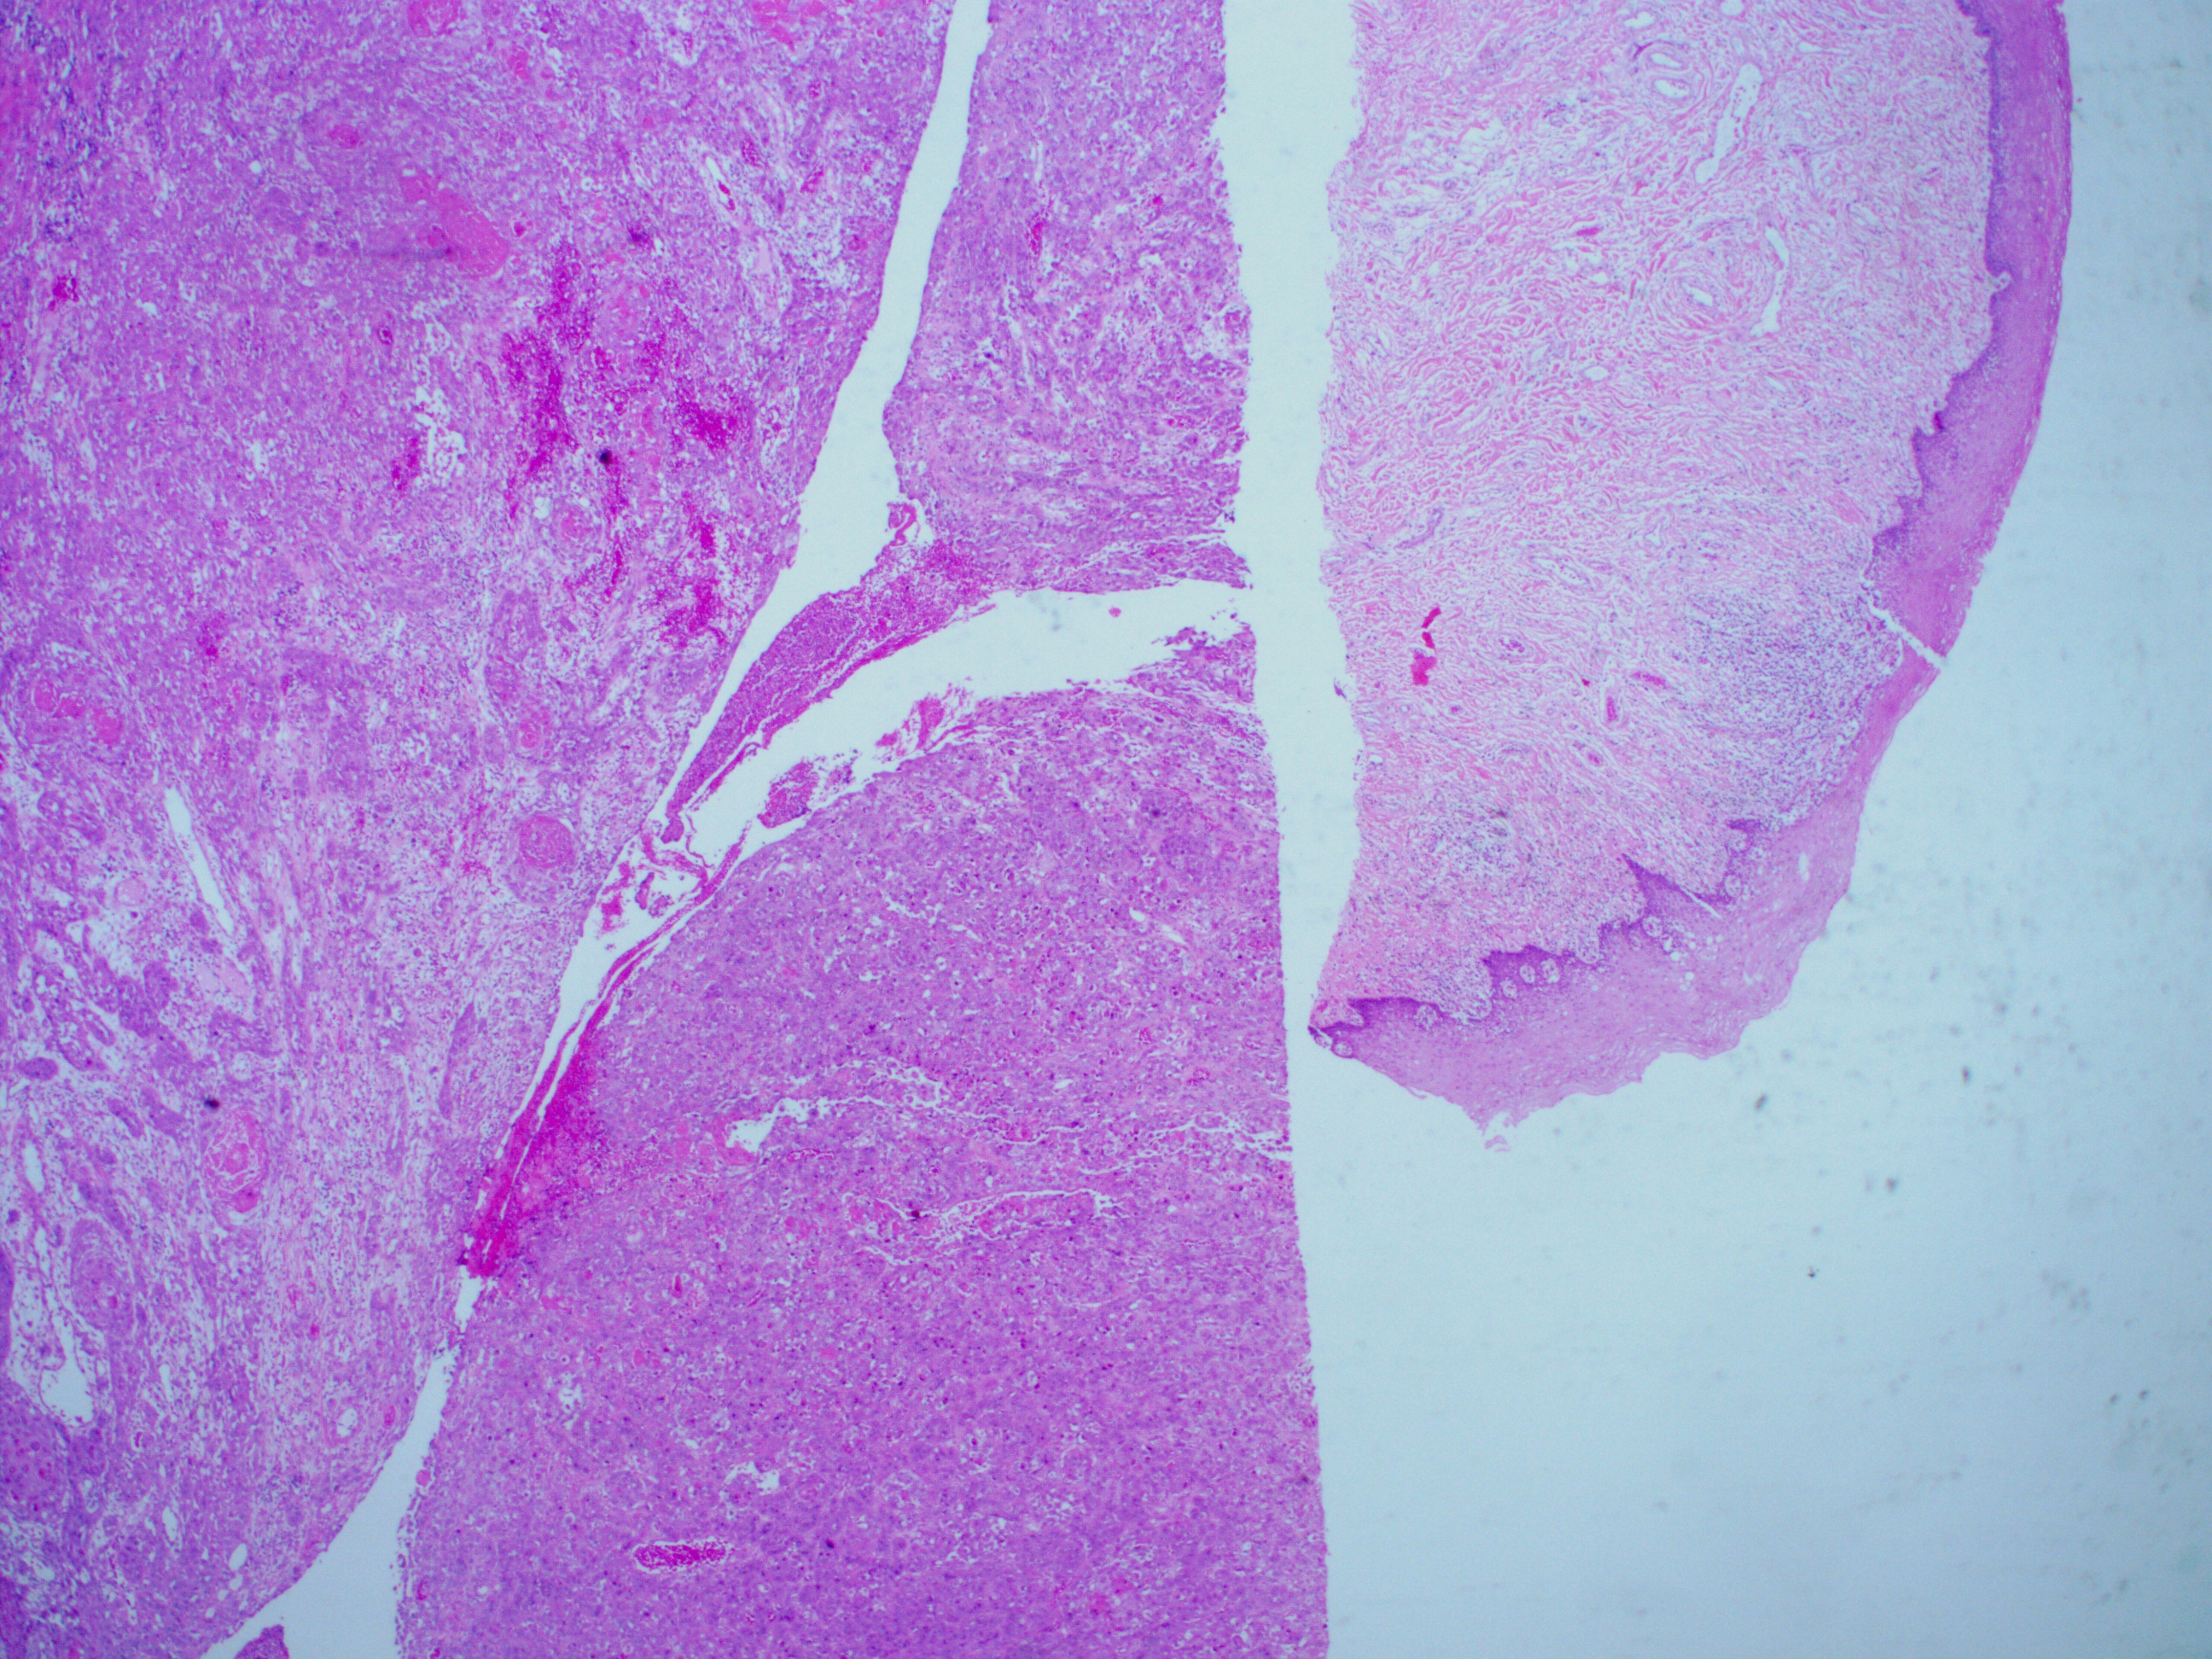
Above: 2x objective.
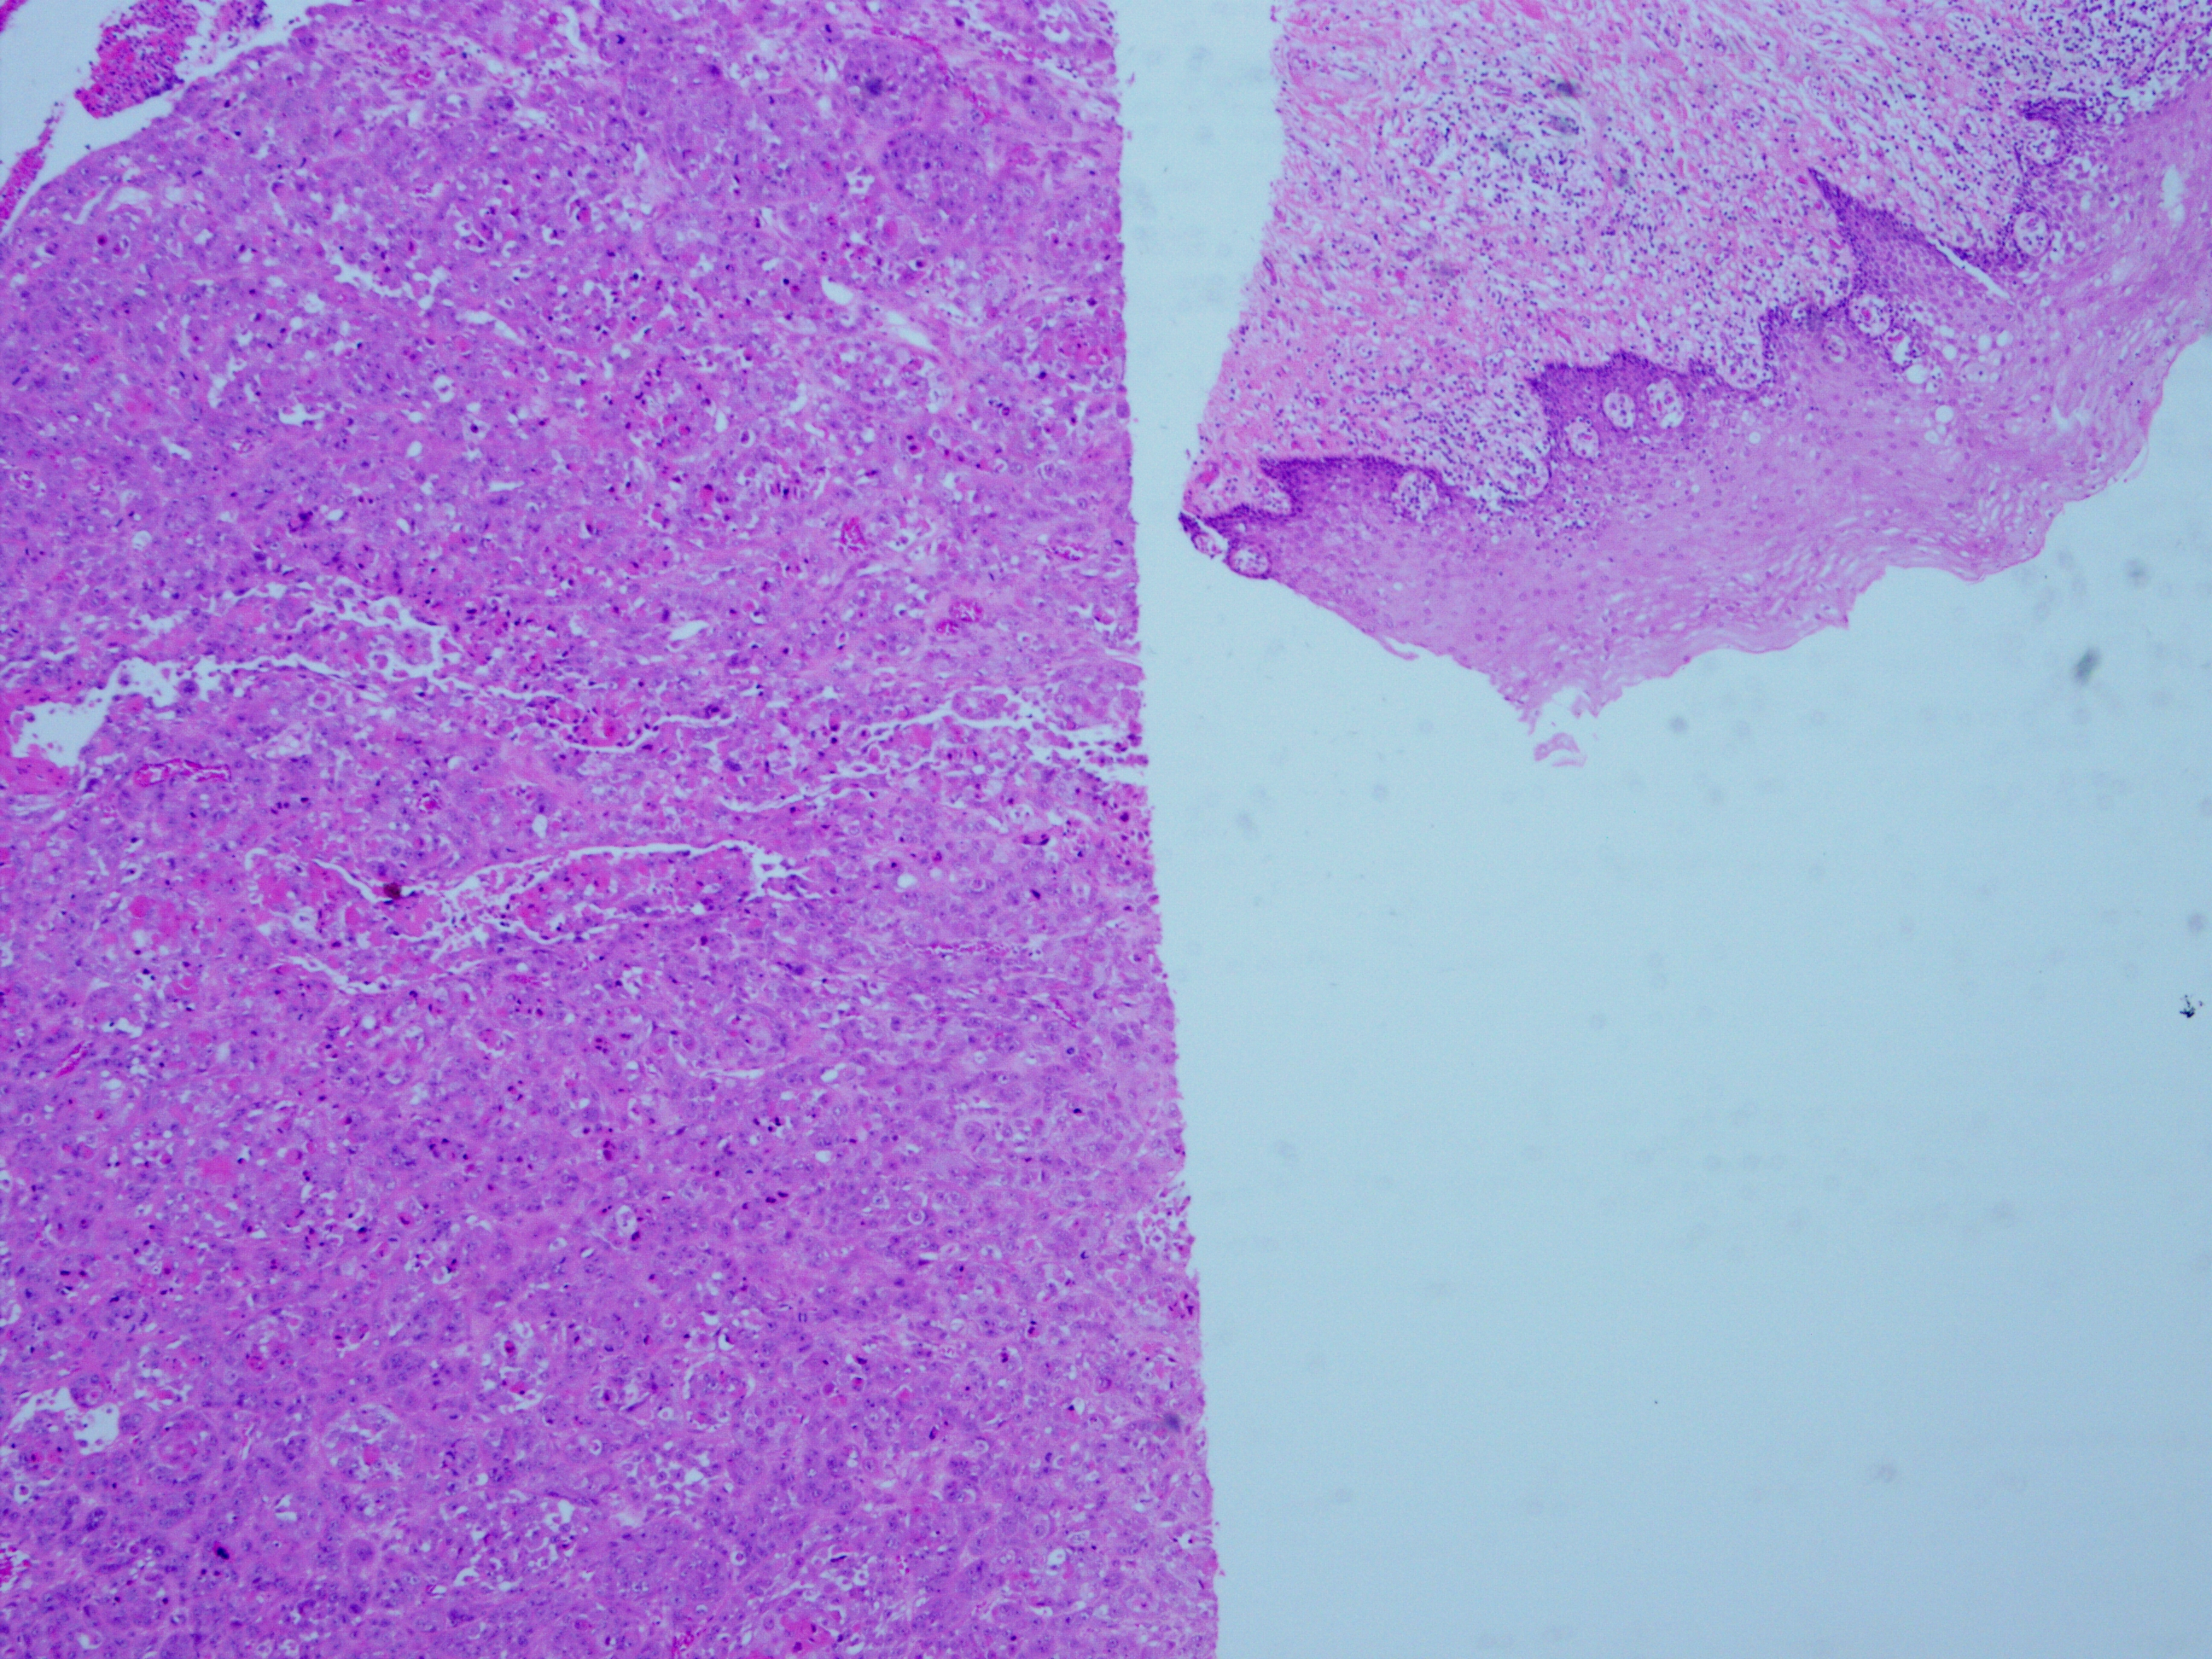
Above: 4x objective.
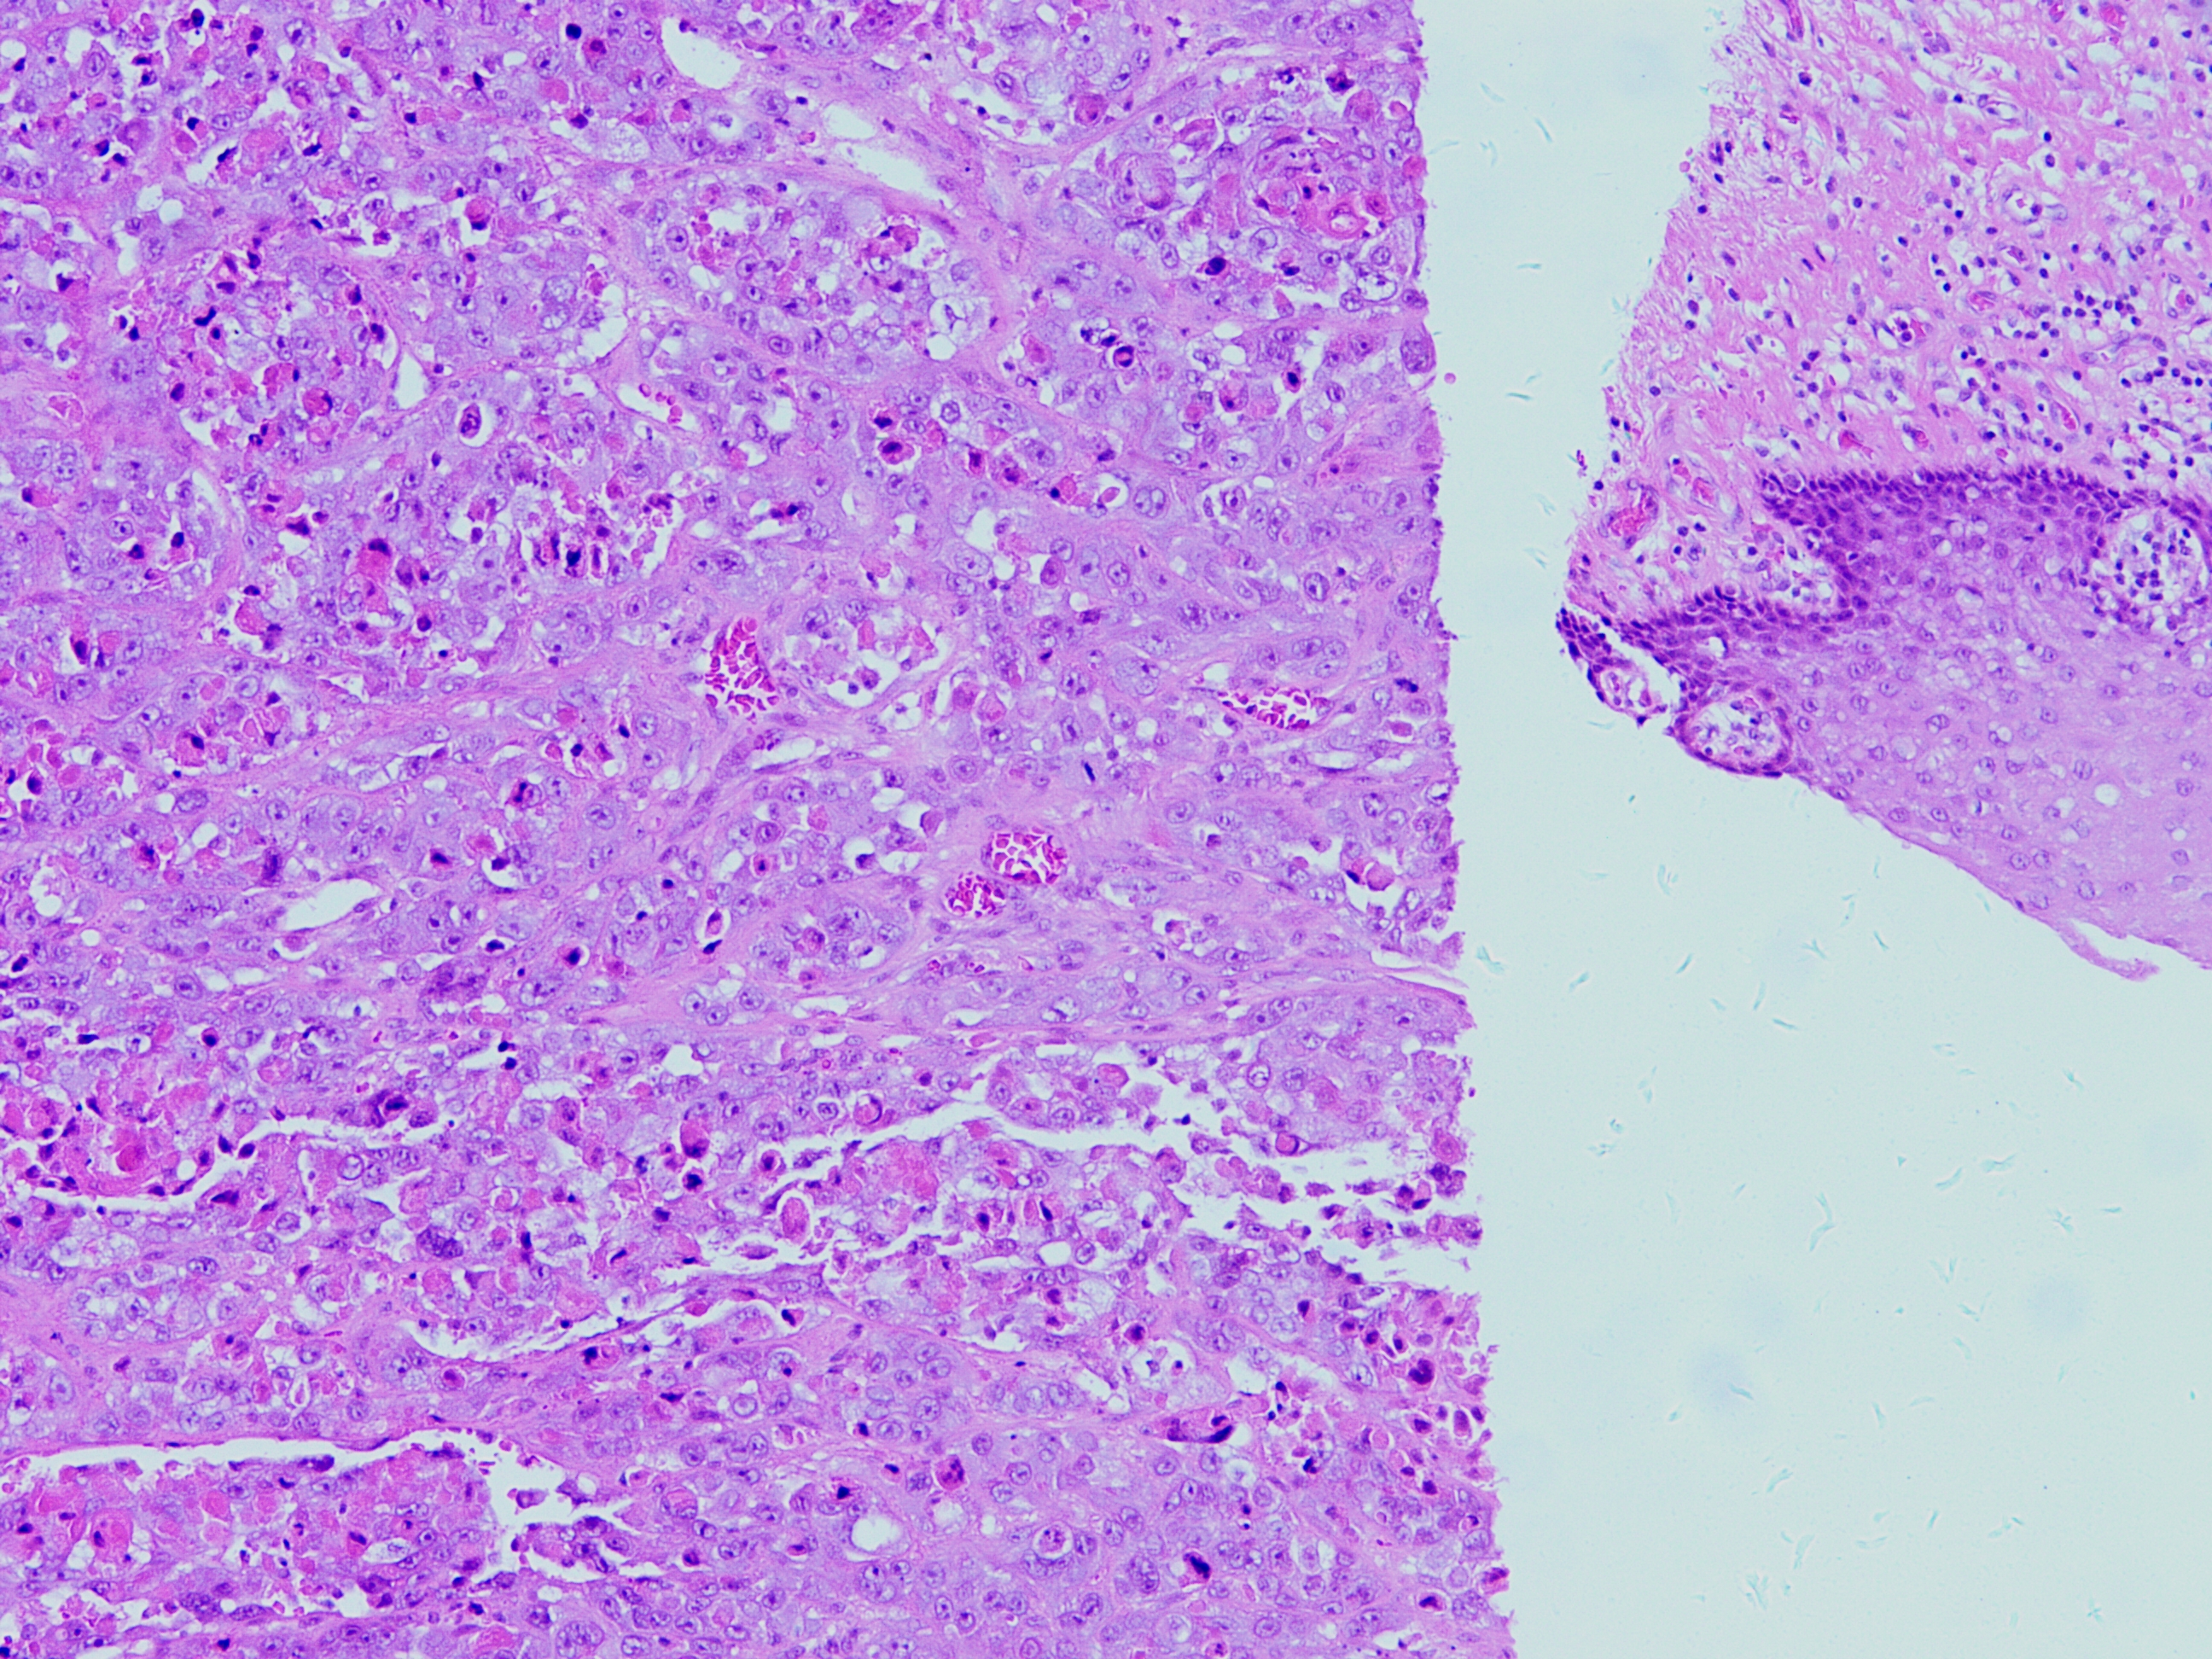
Above: 10x objective.
H&E-stained tissue from a patient who had surgery for a lesion of the inner cheek. The photos show the tumor.
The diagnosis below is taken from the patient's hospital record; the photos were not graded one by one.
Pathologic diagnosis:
Poorly differentiated squamous cell carcinoma of the inner cheek.